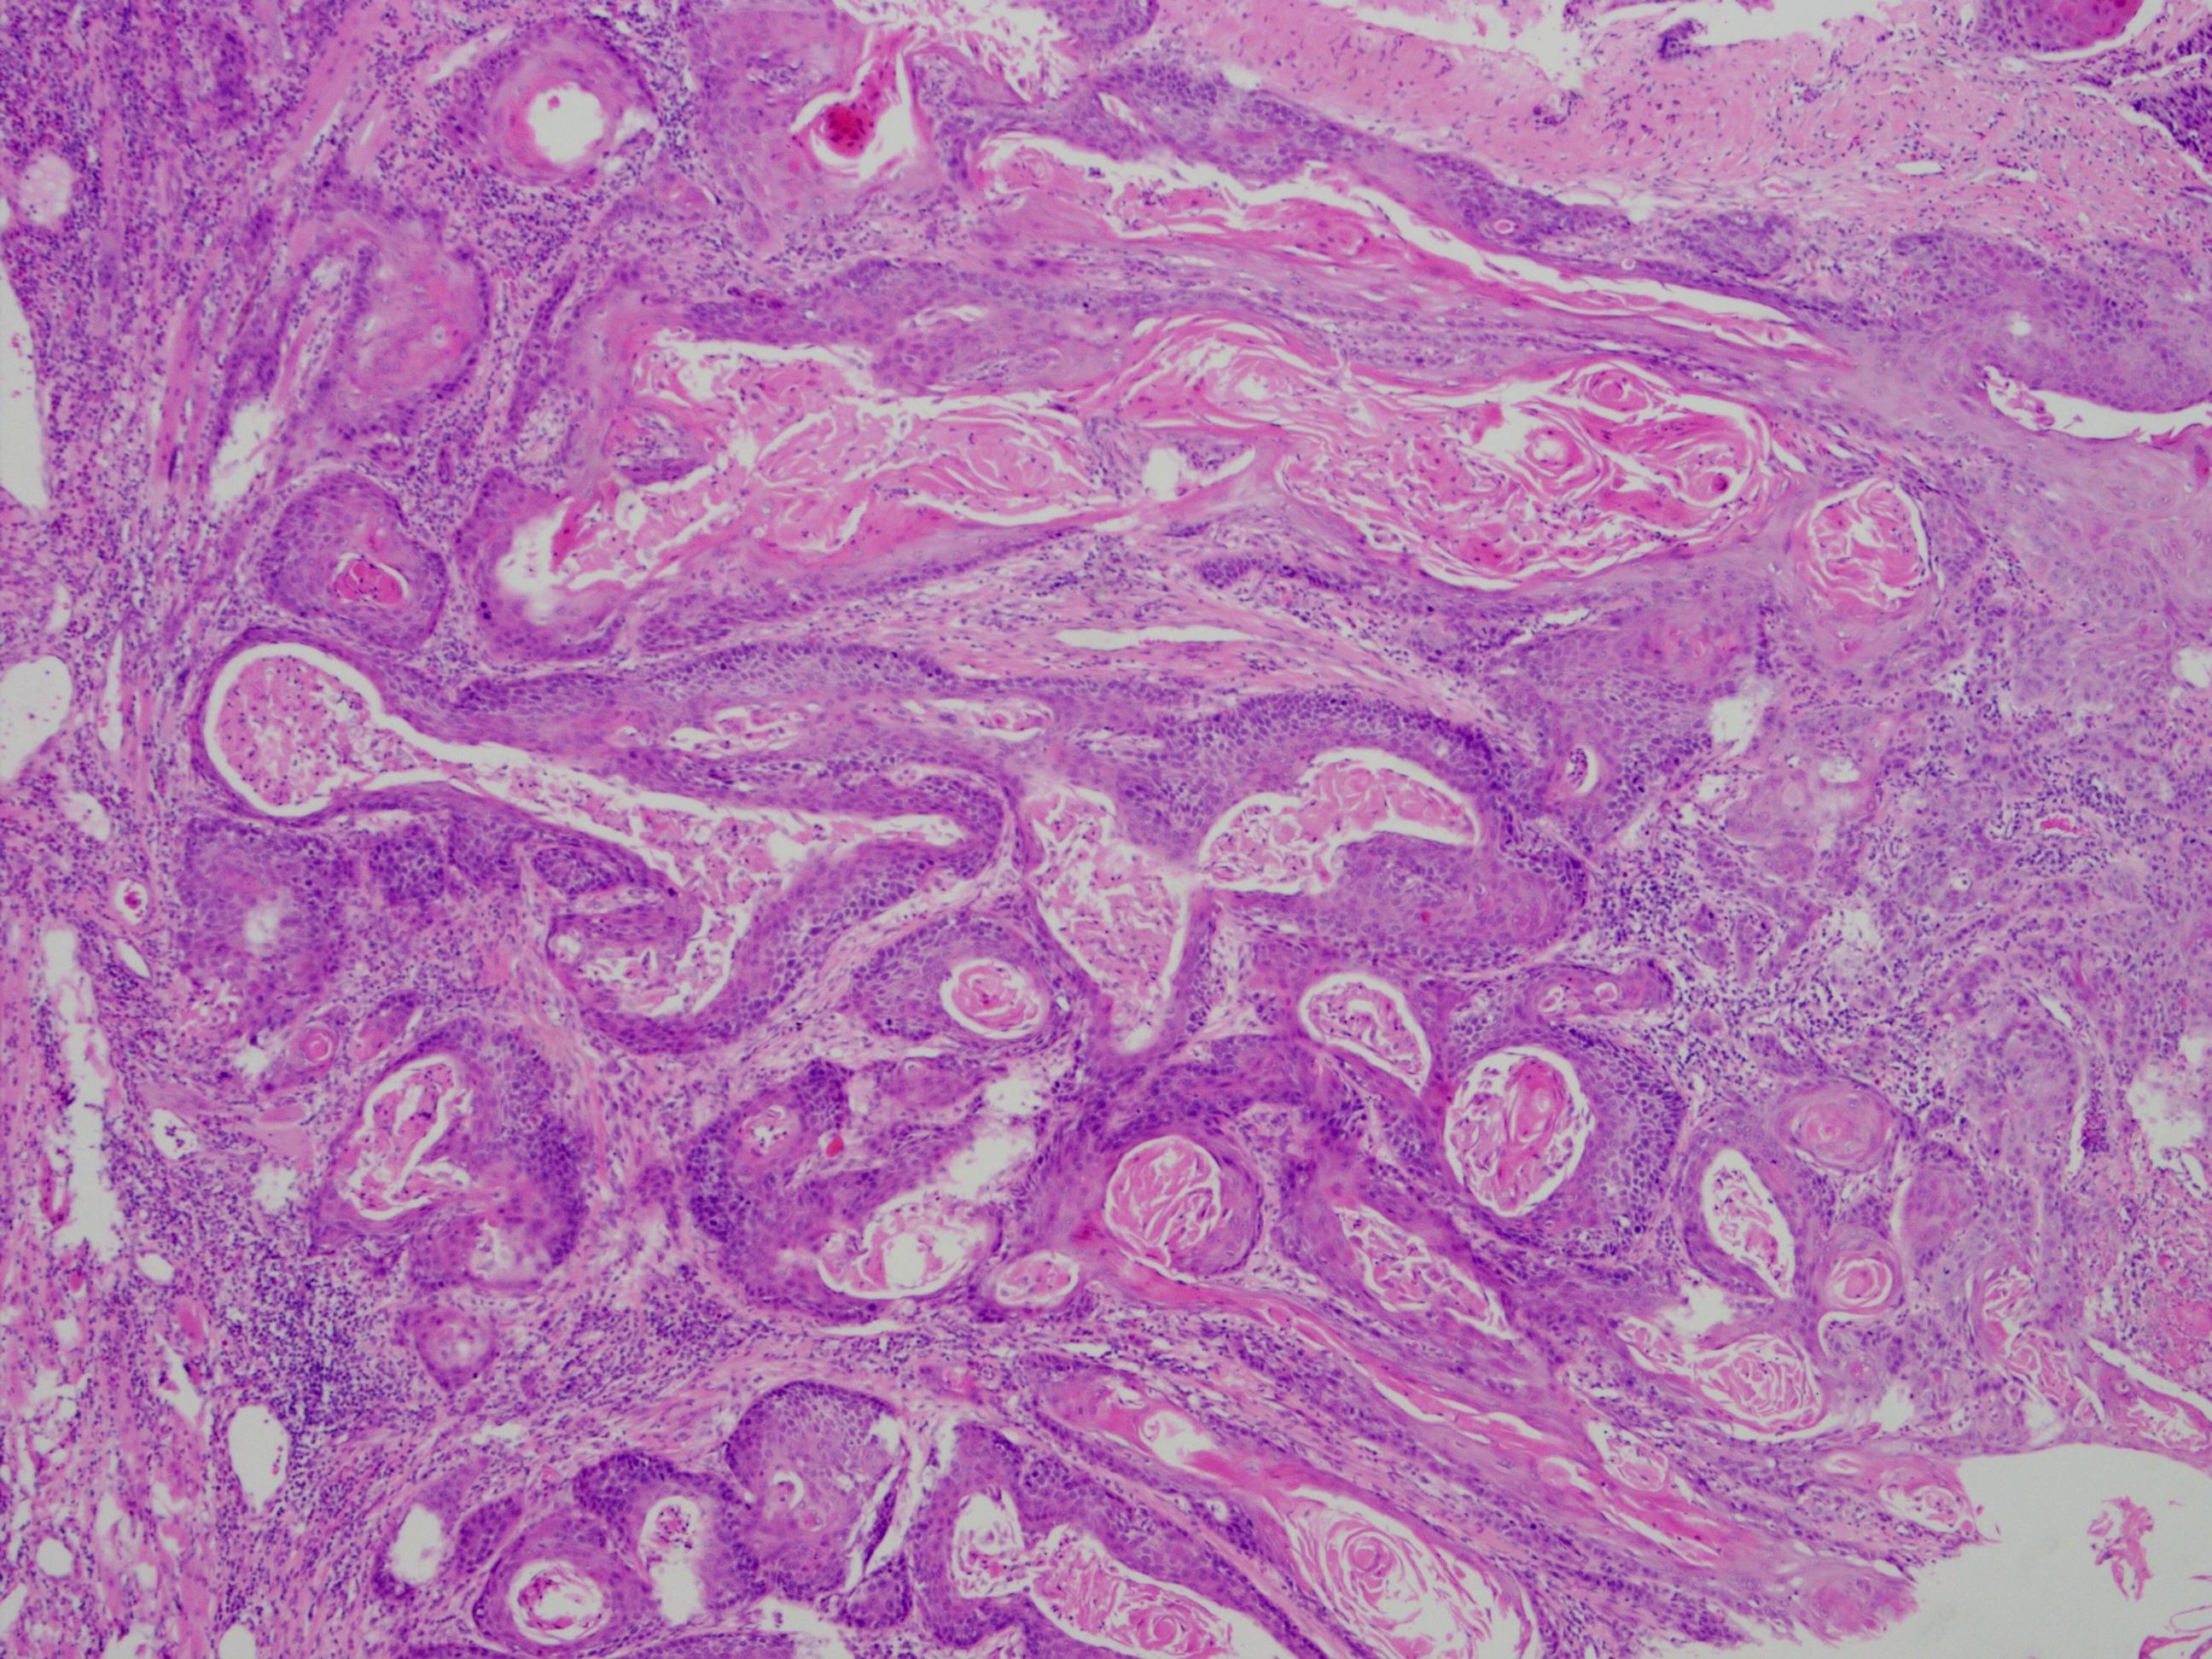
Above: original magnification ×40.
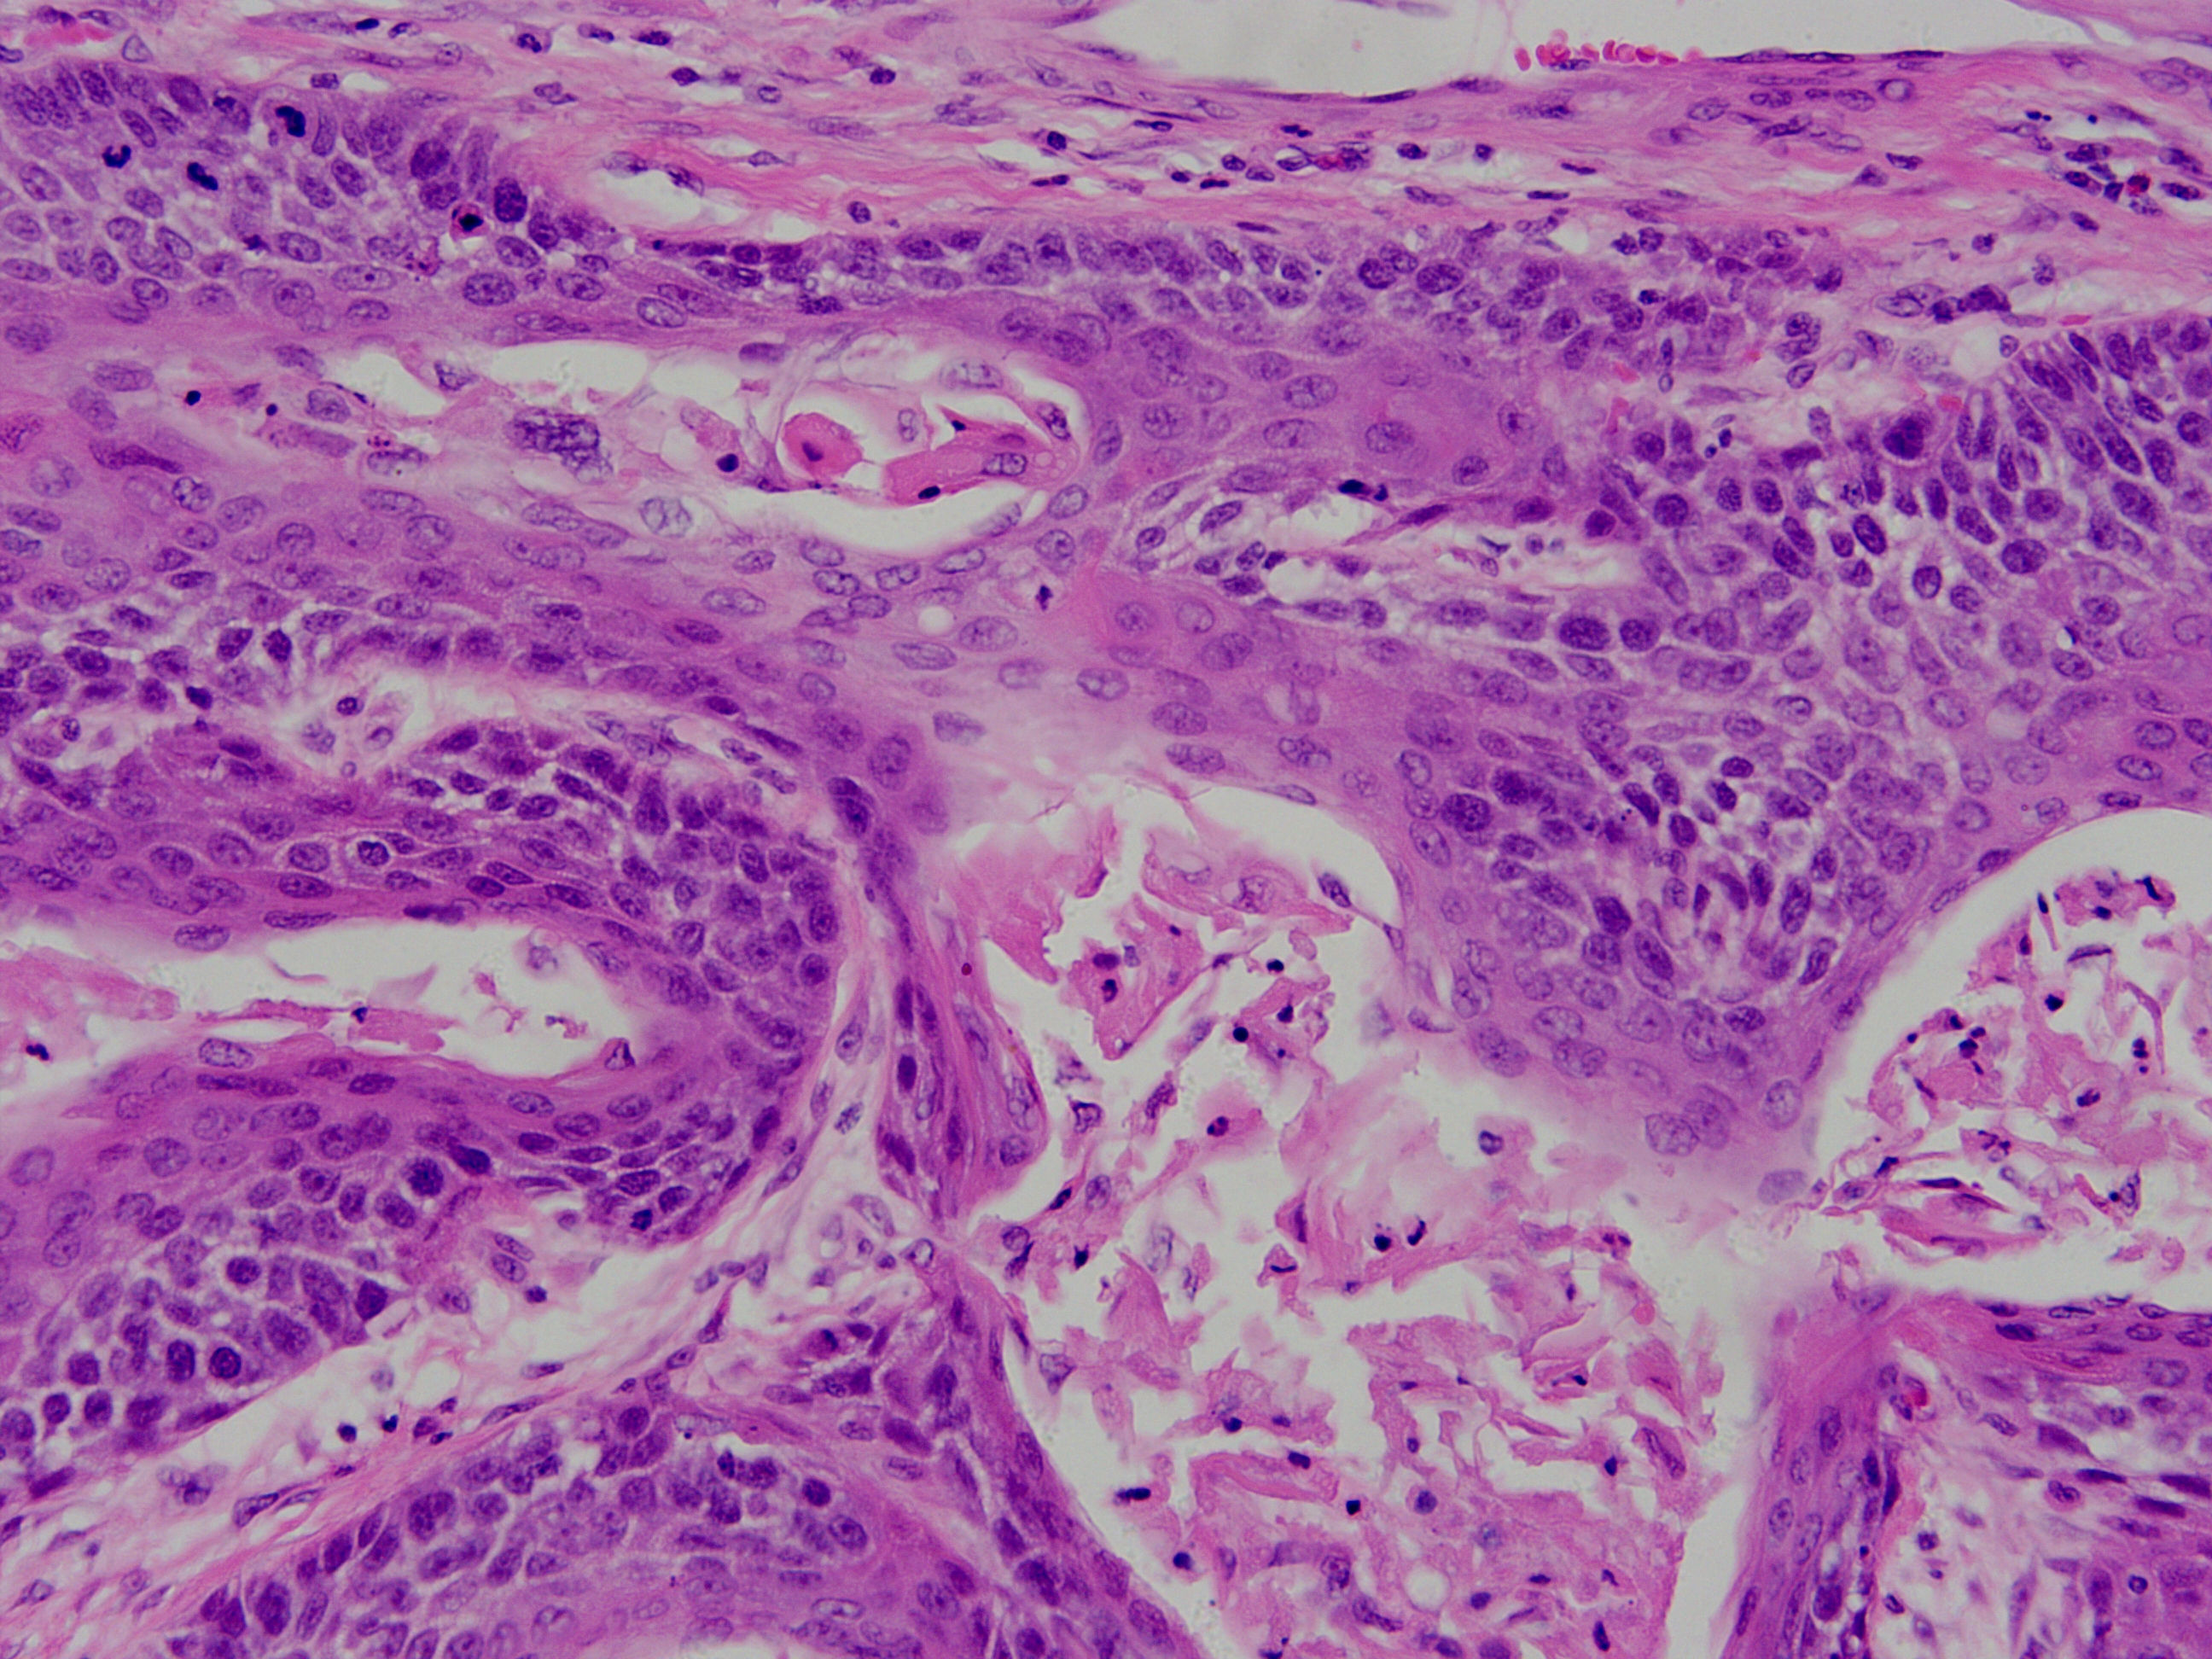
Above: original magnification ×200.
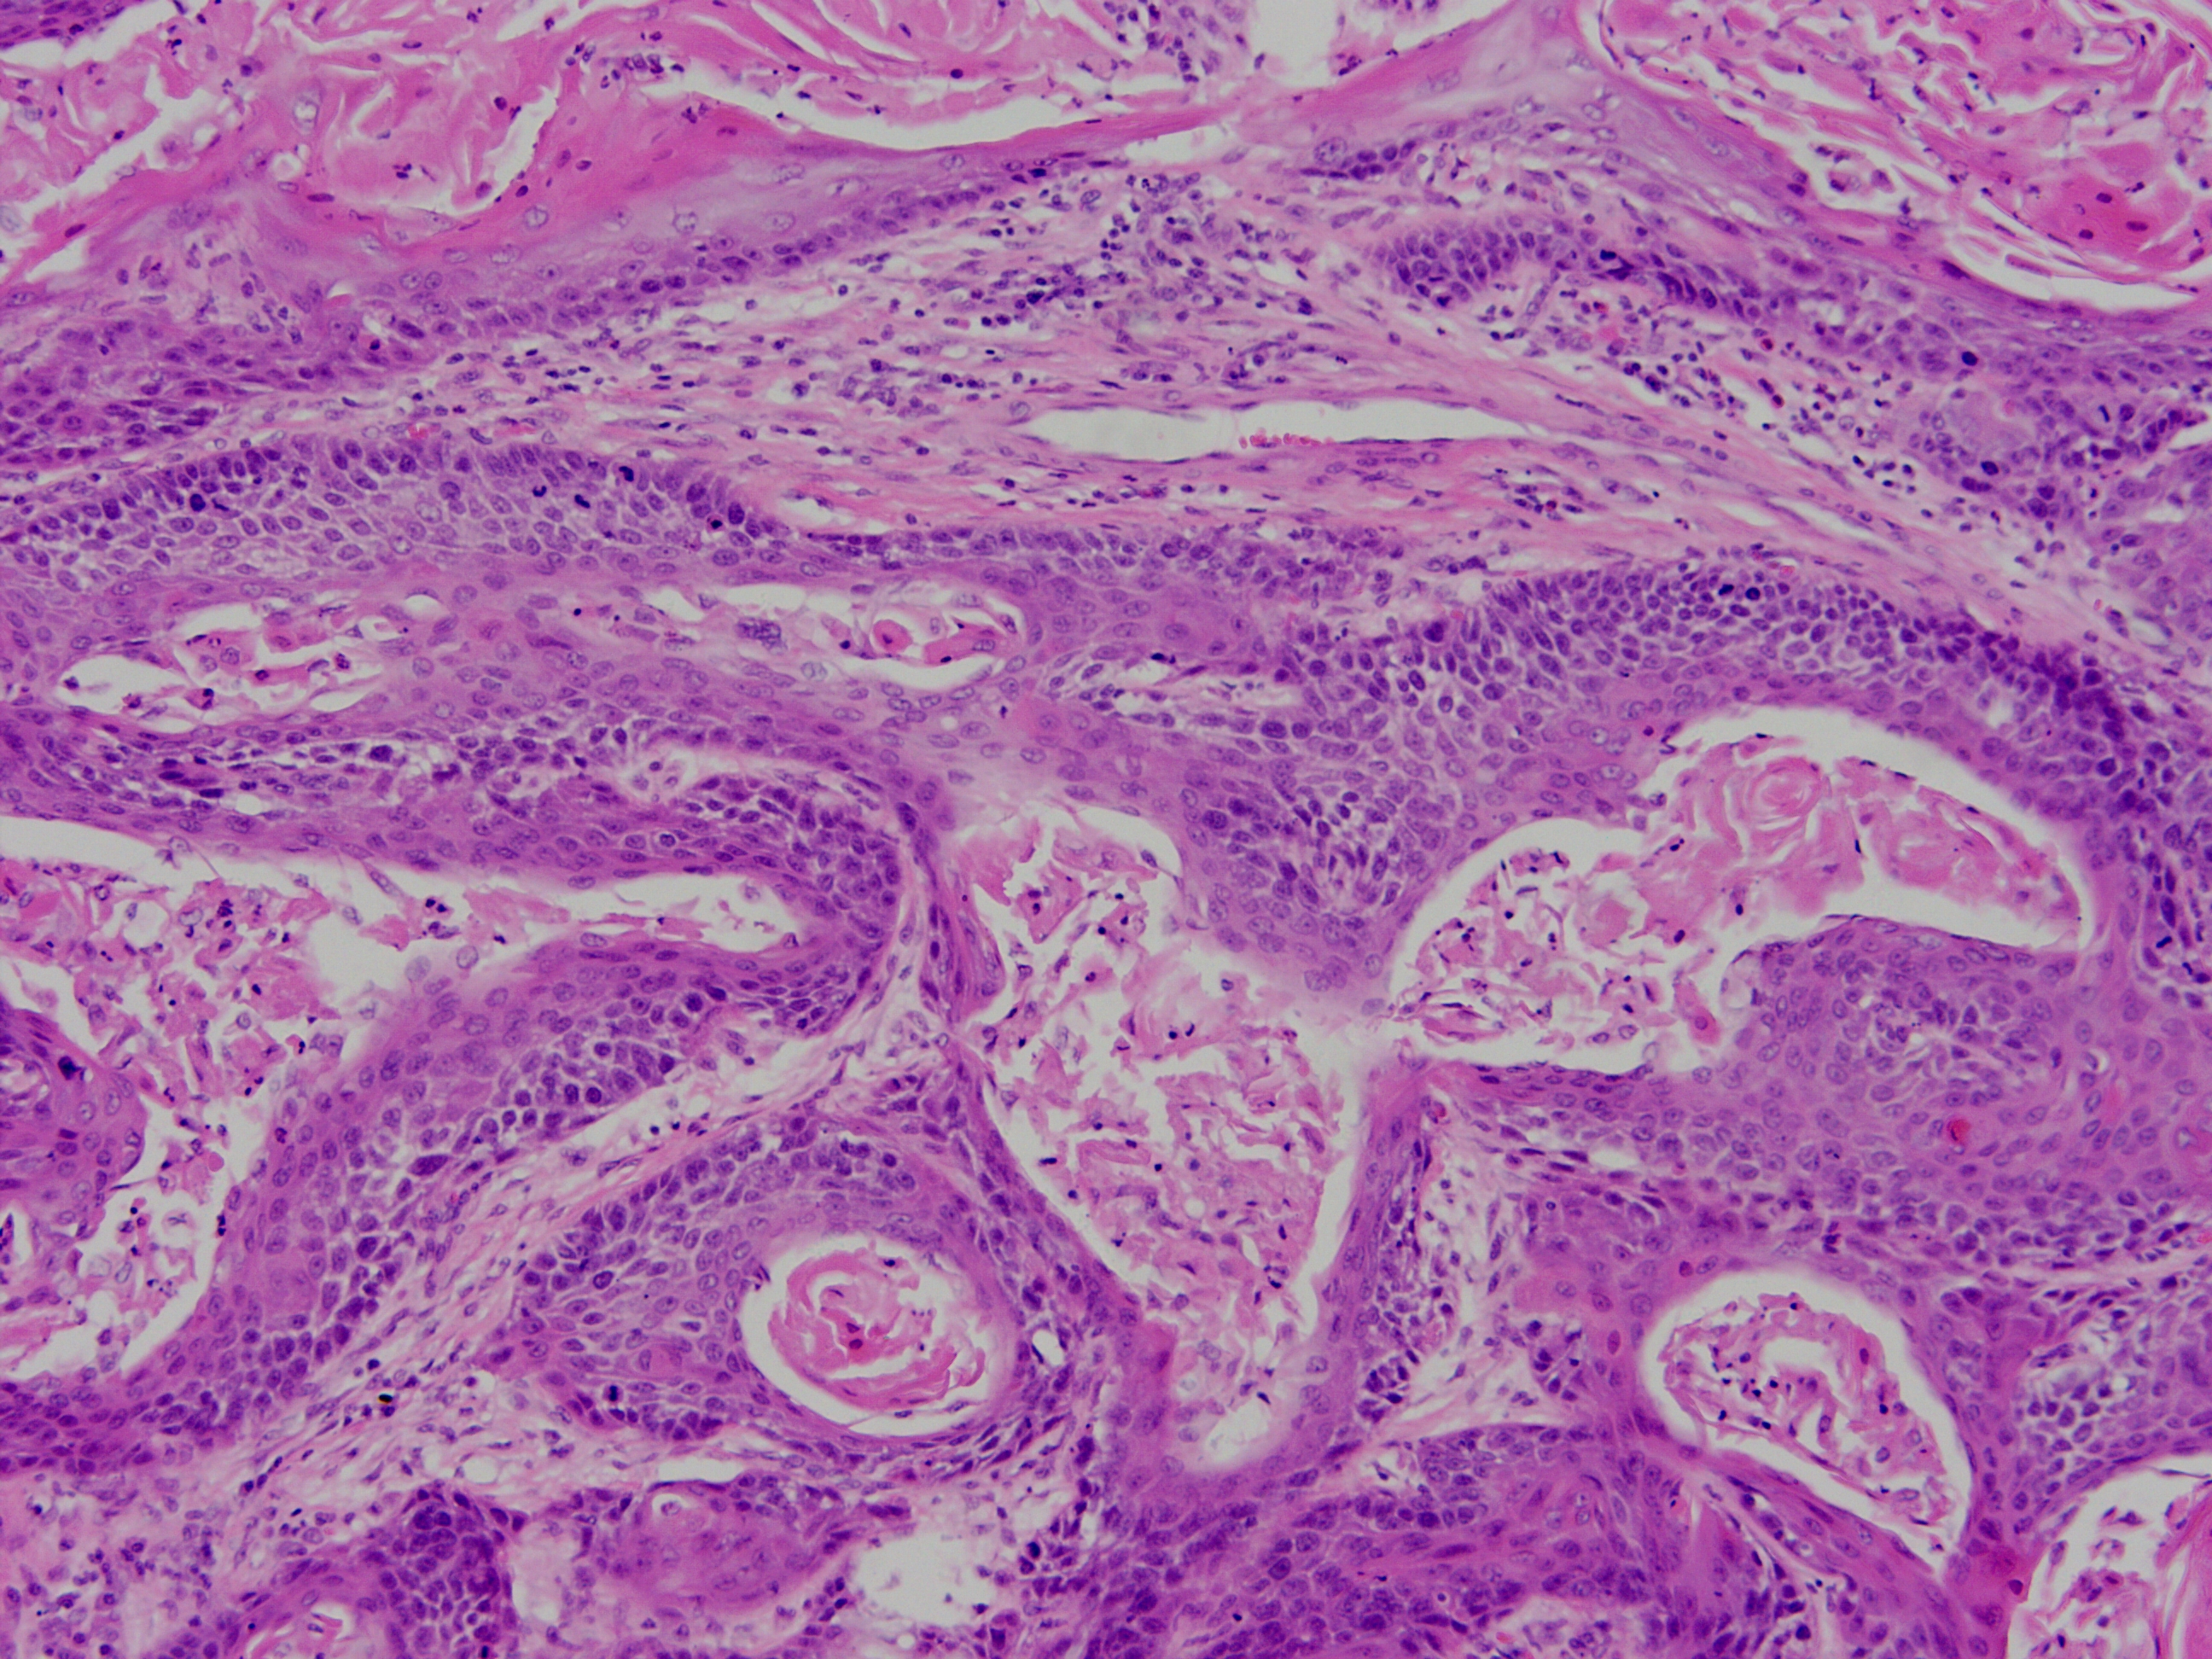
Above: original magnification ×100.
Light microscopy, hematoxylin and eosin stain, tissue from the tongue. In view is the core of the tumor.
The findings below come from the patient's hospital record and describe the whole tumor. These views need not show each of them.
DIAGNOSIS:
Moderately differentiated squamous cell carcinoma (G2).
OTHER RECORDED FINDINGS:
The patient's record lists metastasis to head and neck lymph nodes. No evidence of perineural invasion or vascular invasion is recorded. The record gives the surgical margin as clear of tumor.